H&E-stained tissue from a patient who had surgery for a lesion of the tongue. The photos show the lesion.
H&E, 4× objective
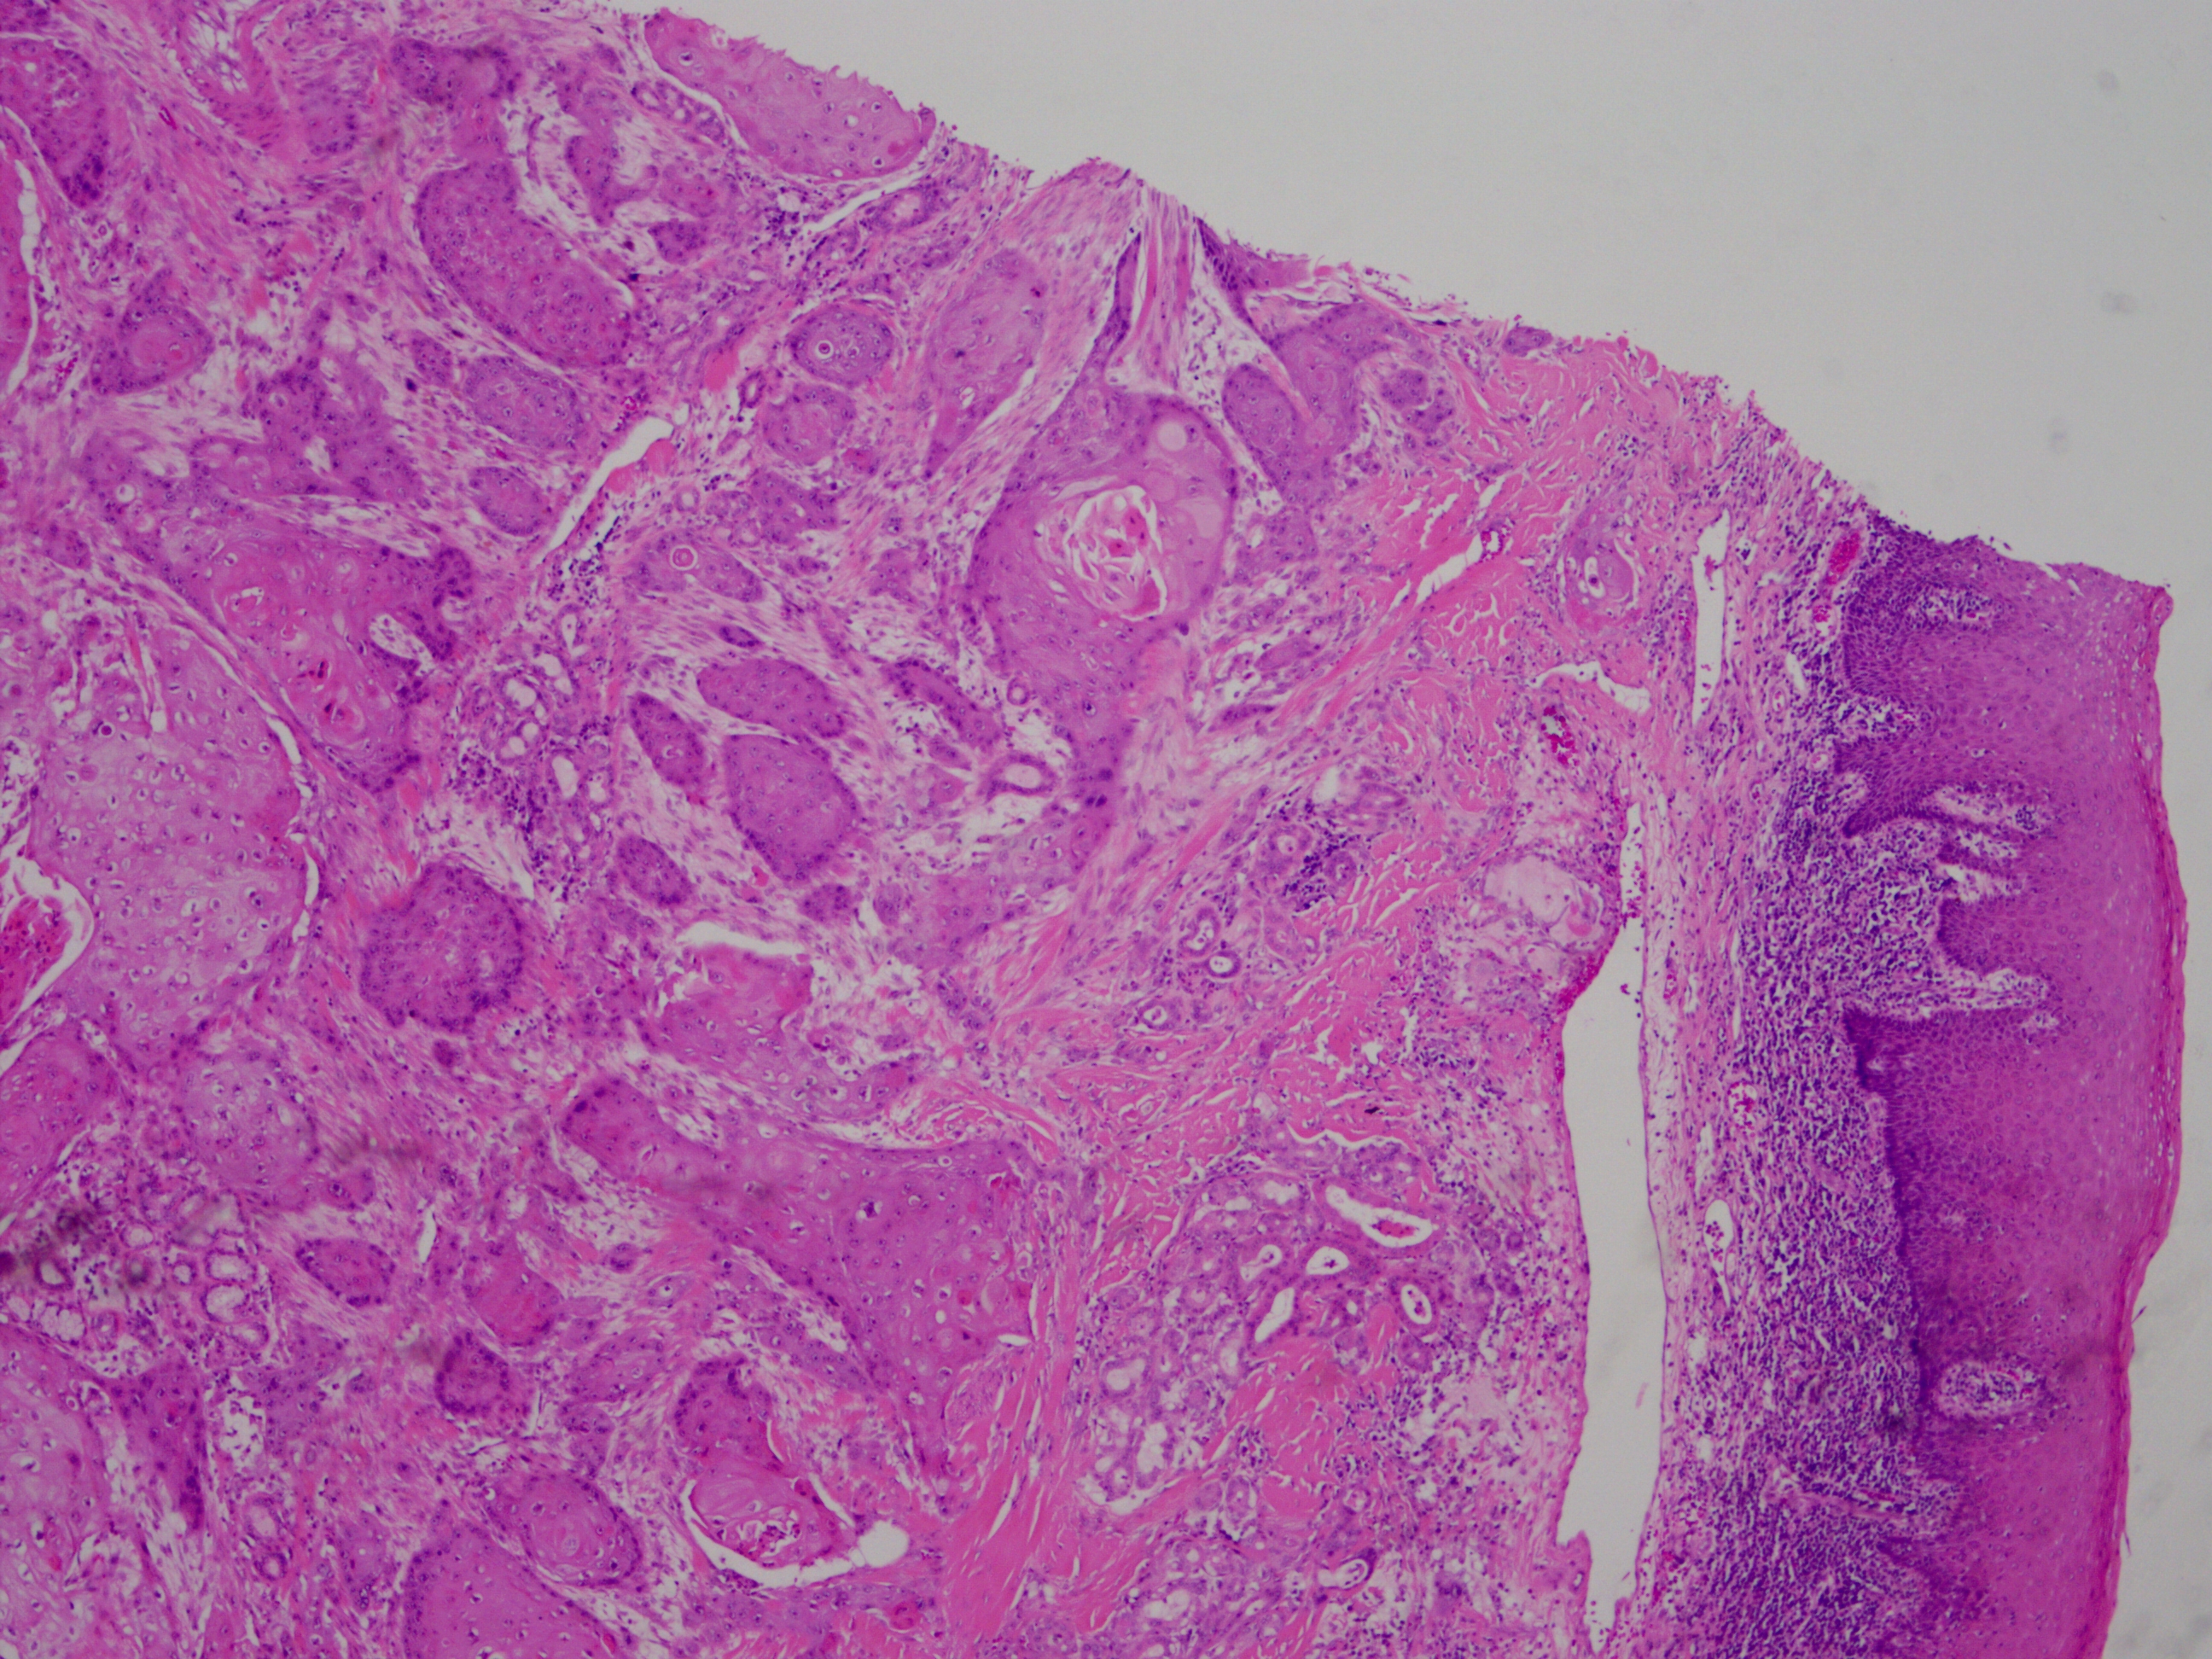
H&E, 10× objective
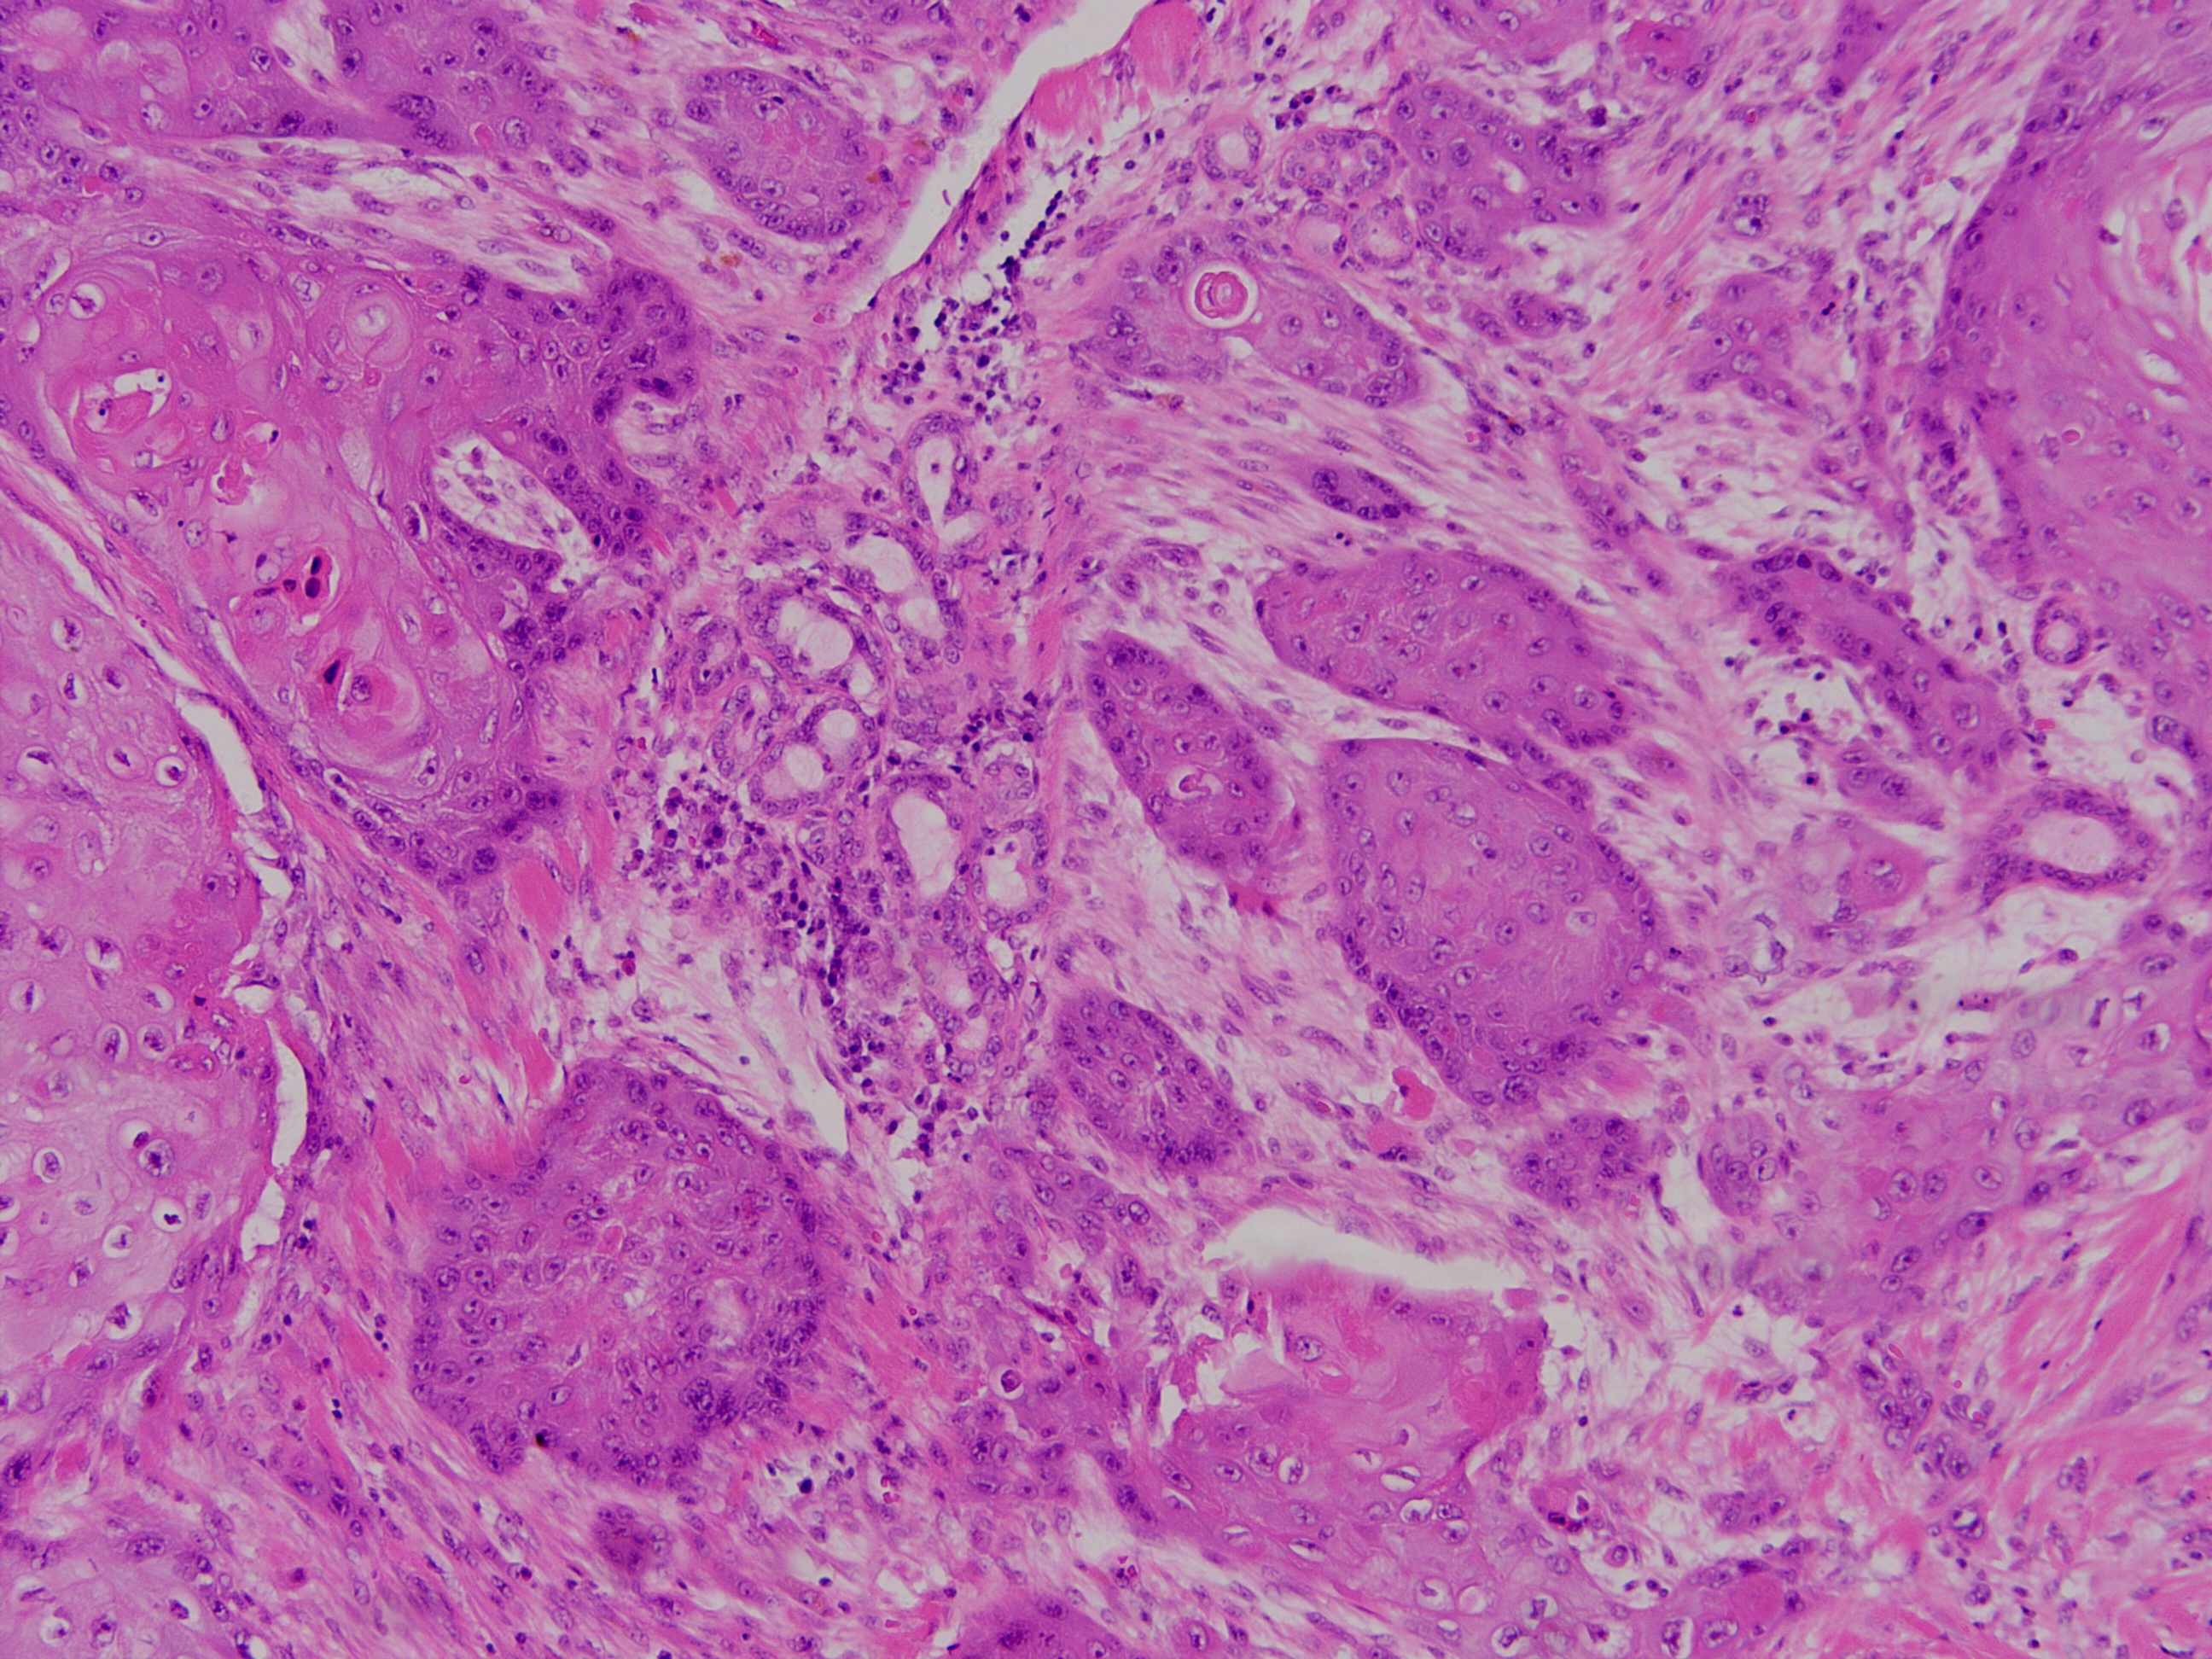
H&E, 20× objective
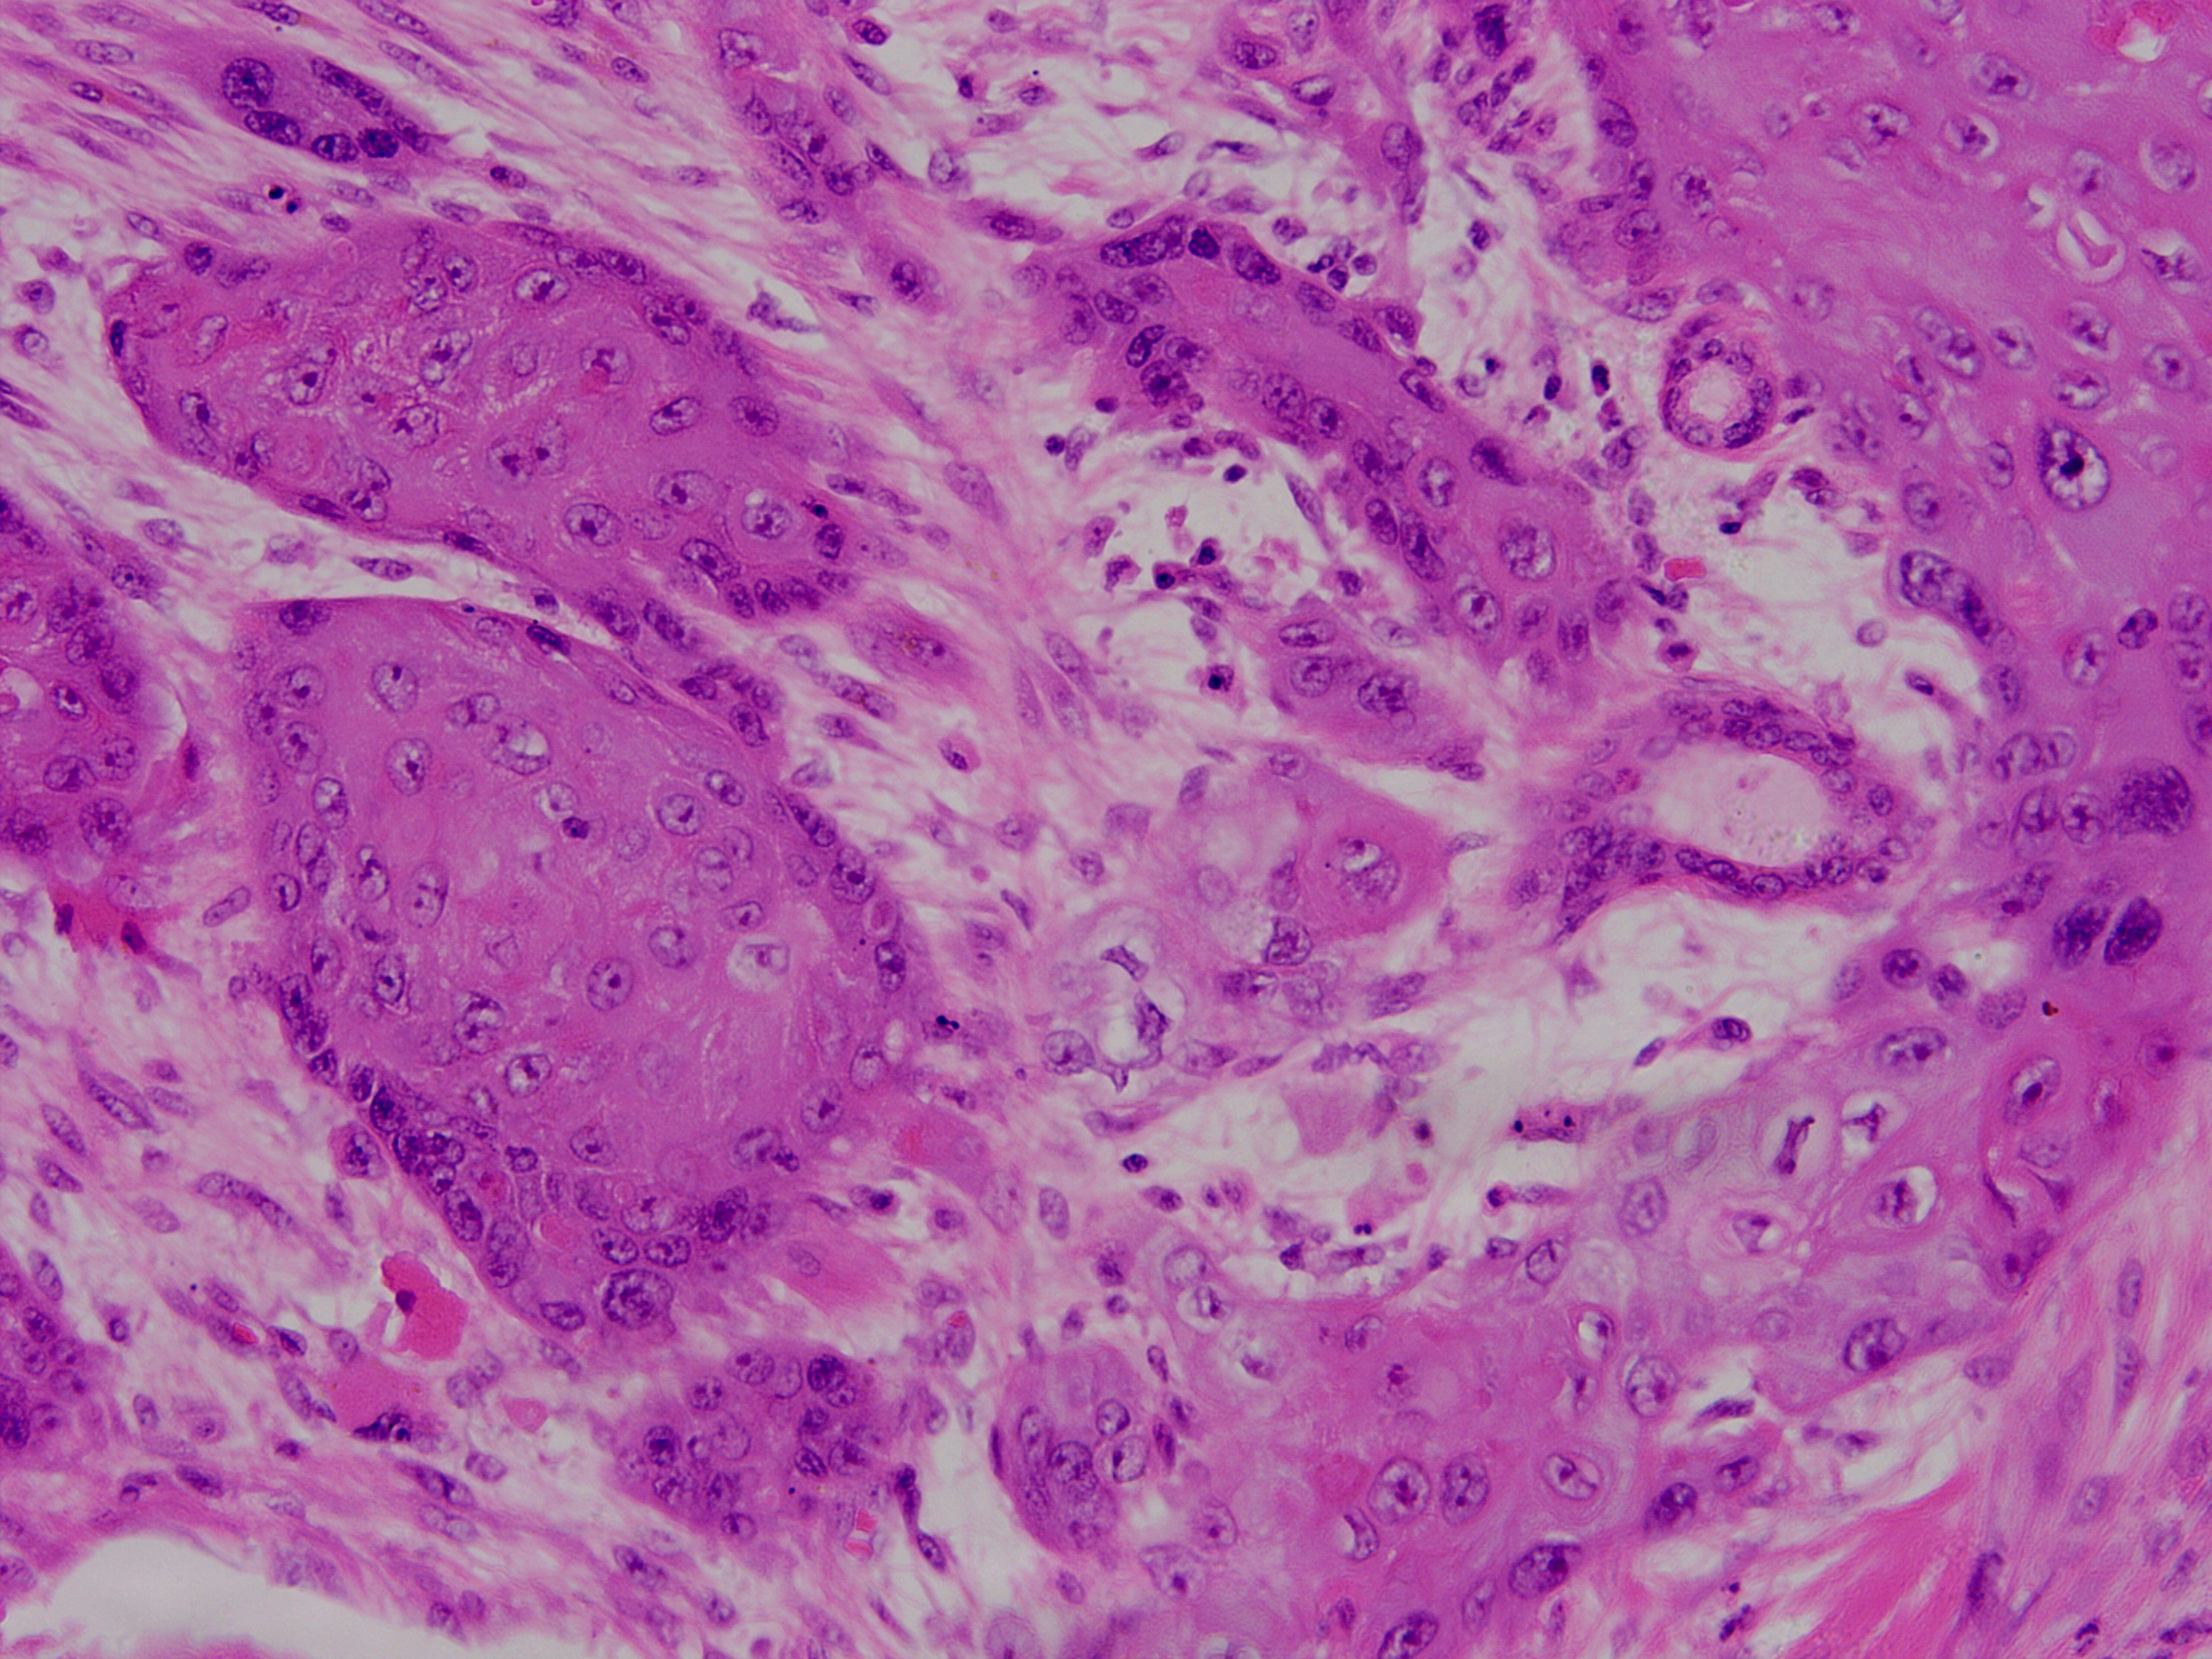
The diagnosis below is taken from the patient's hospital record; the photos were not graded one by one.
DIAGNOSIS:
Oral squamous cell carcinoma, moderately differentiated.